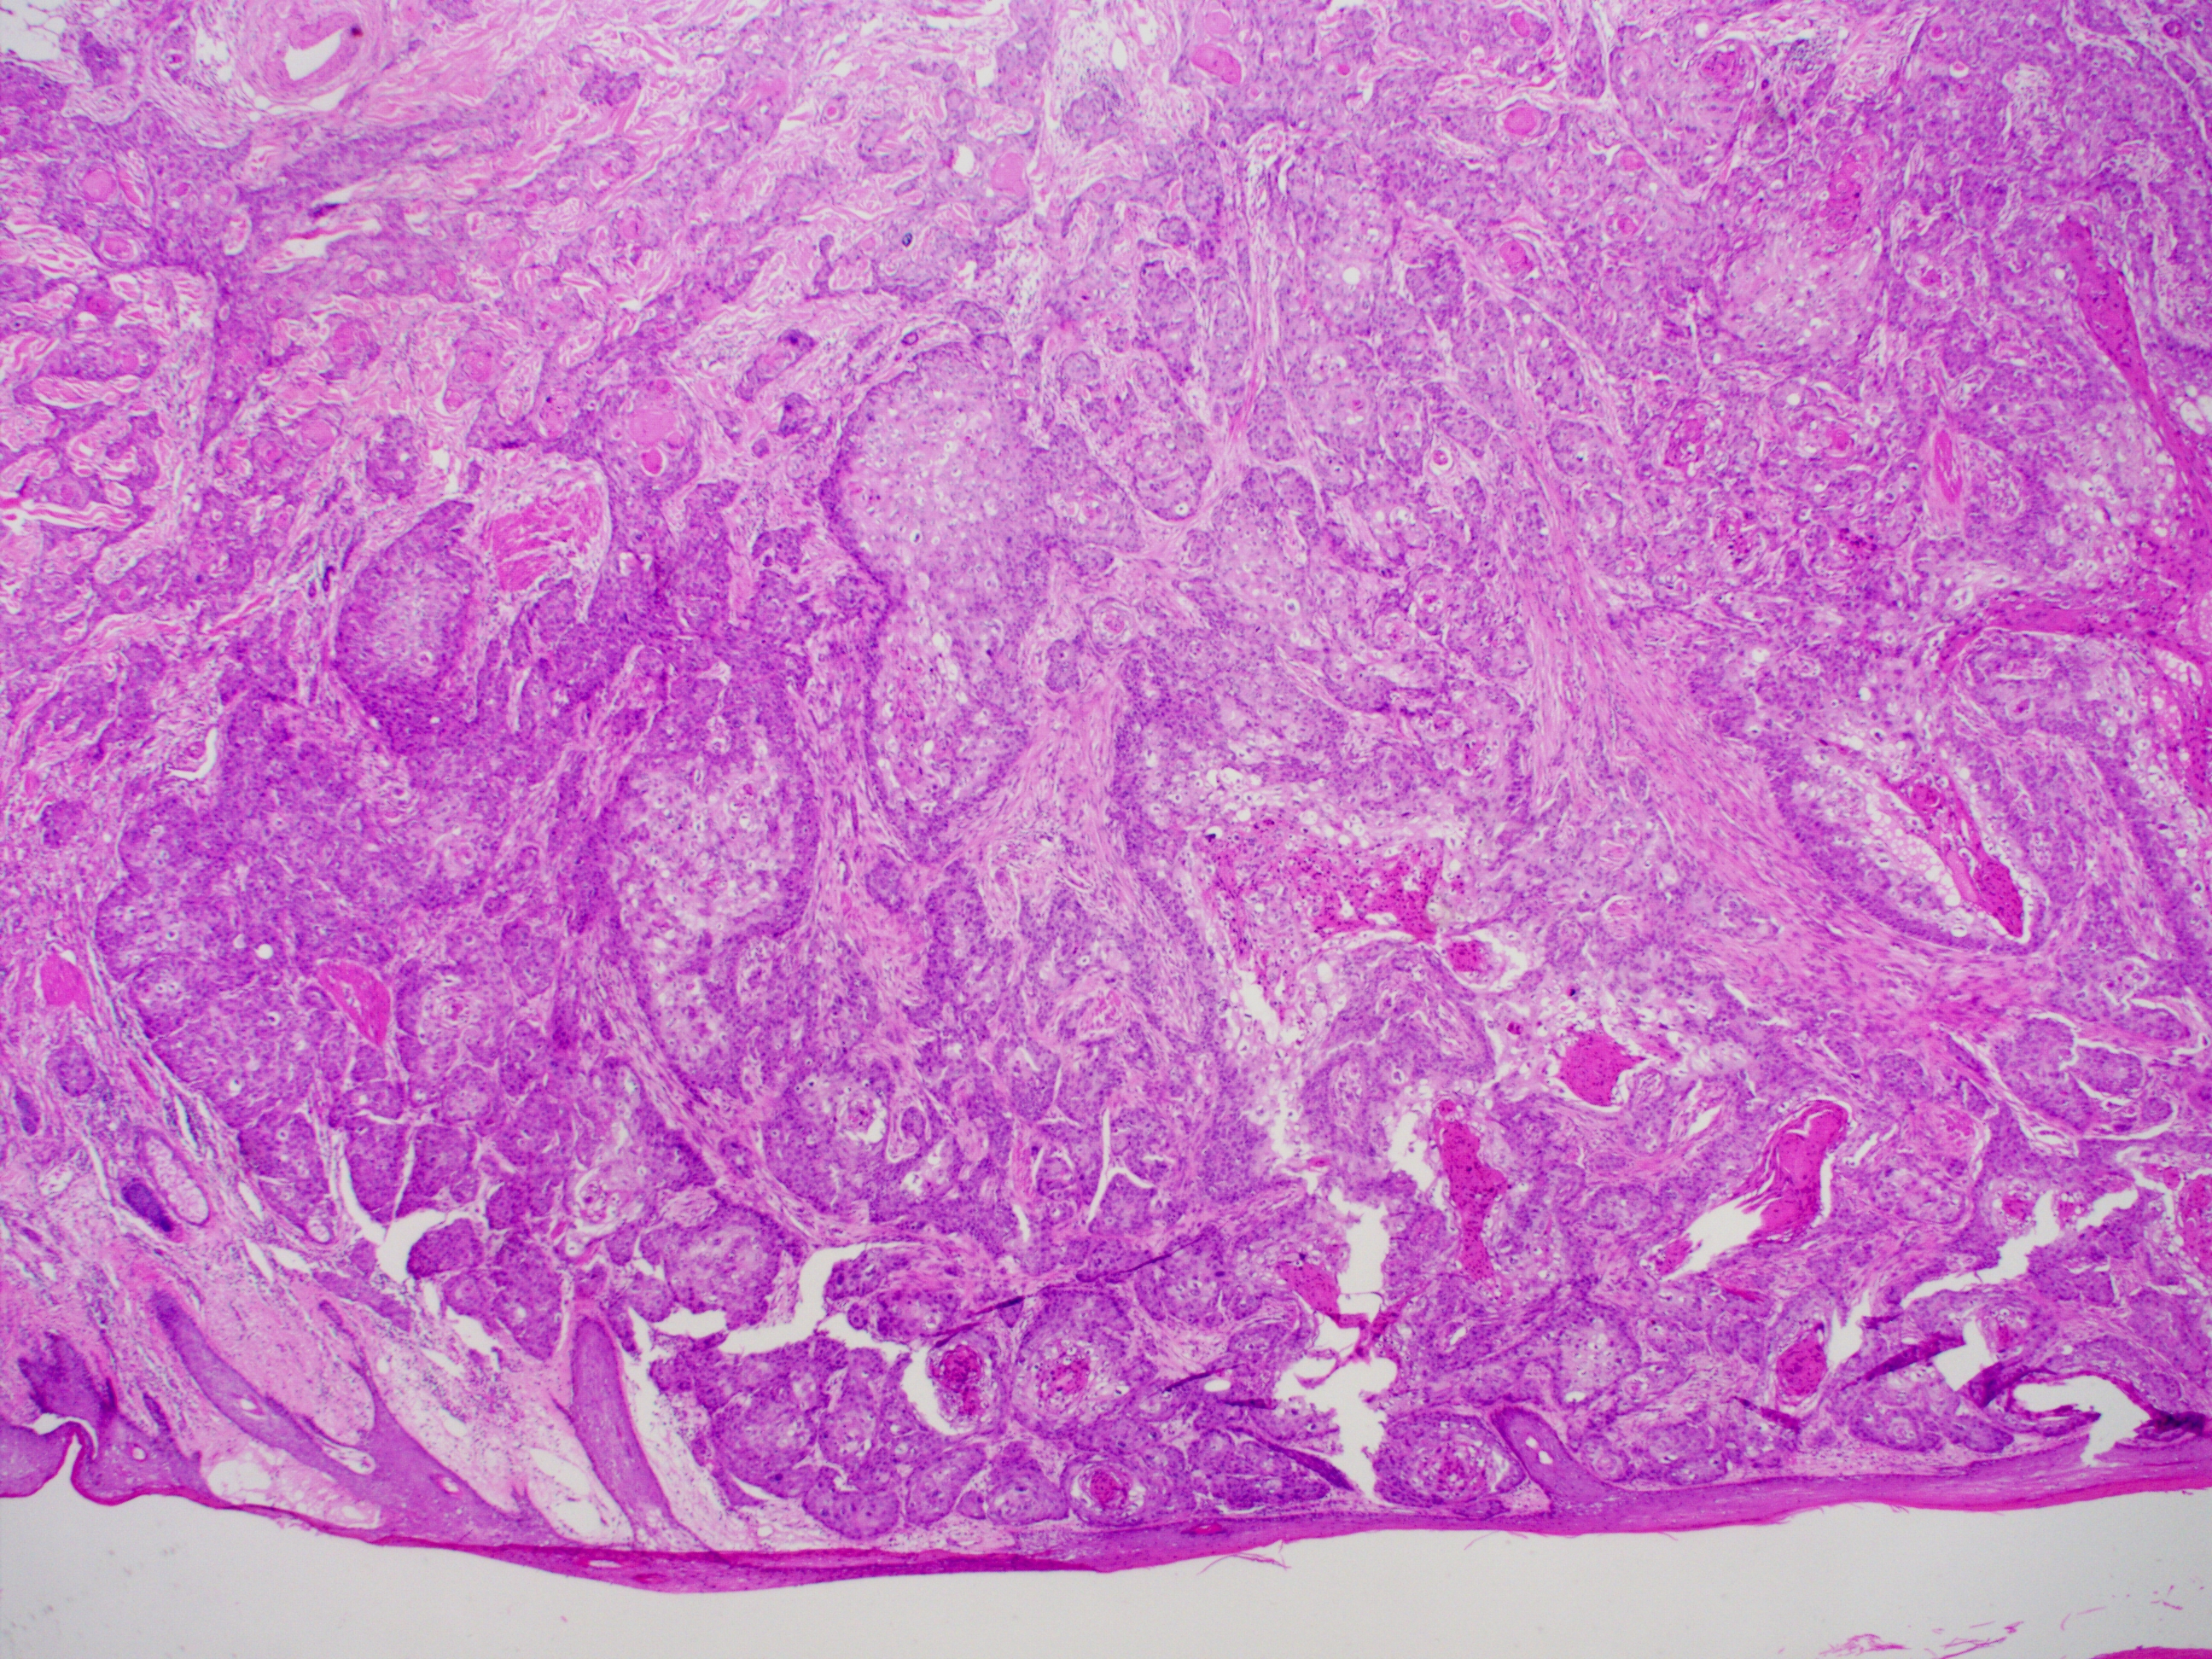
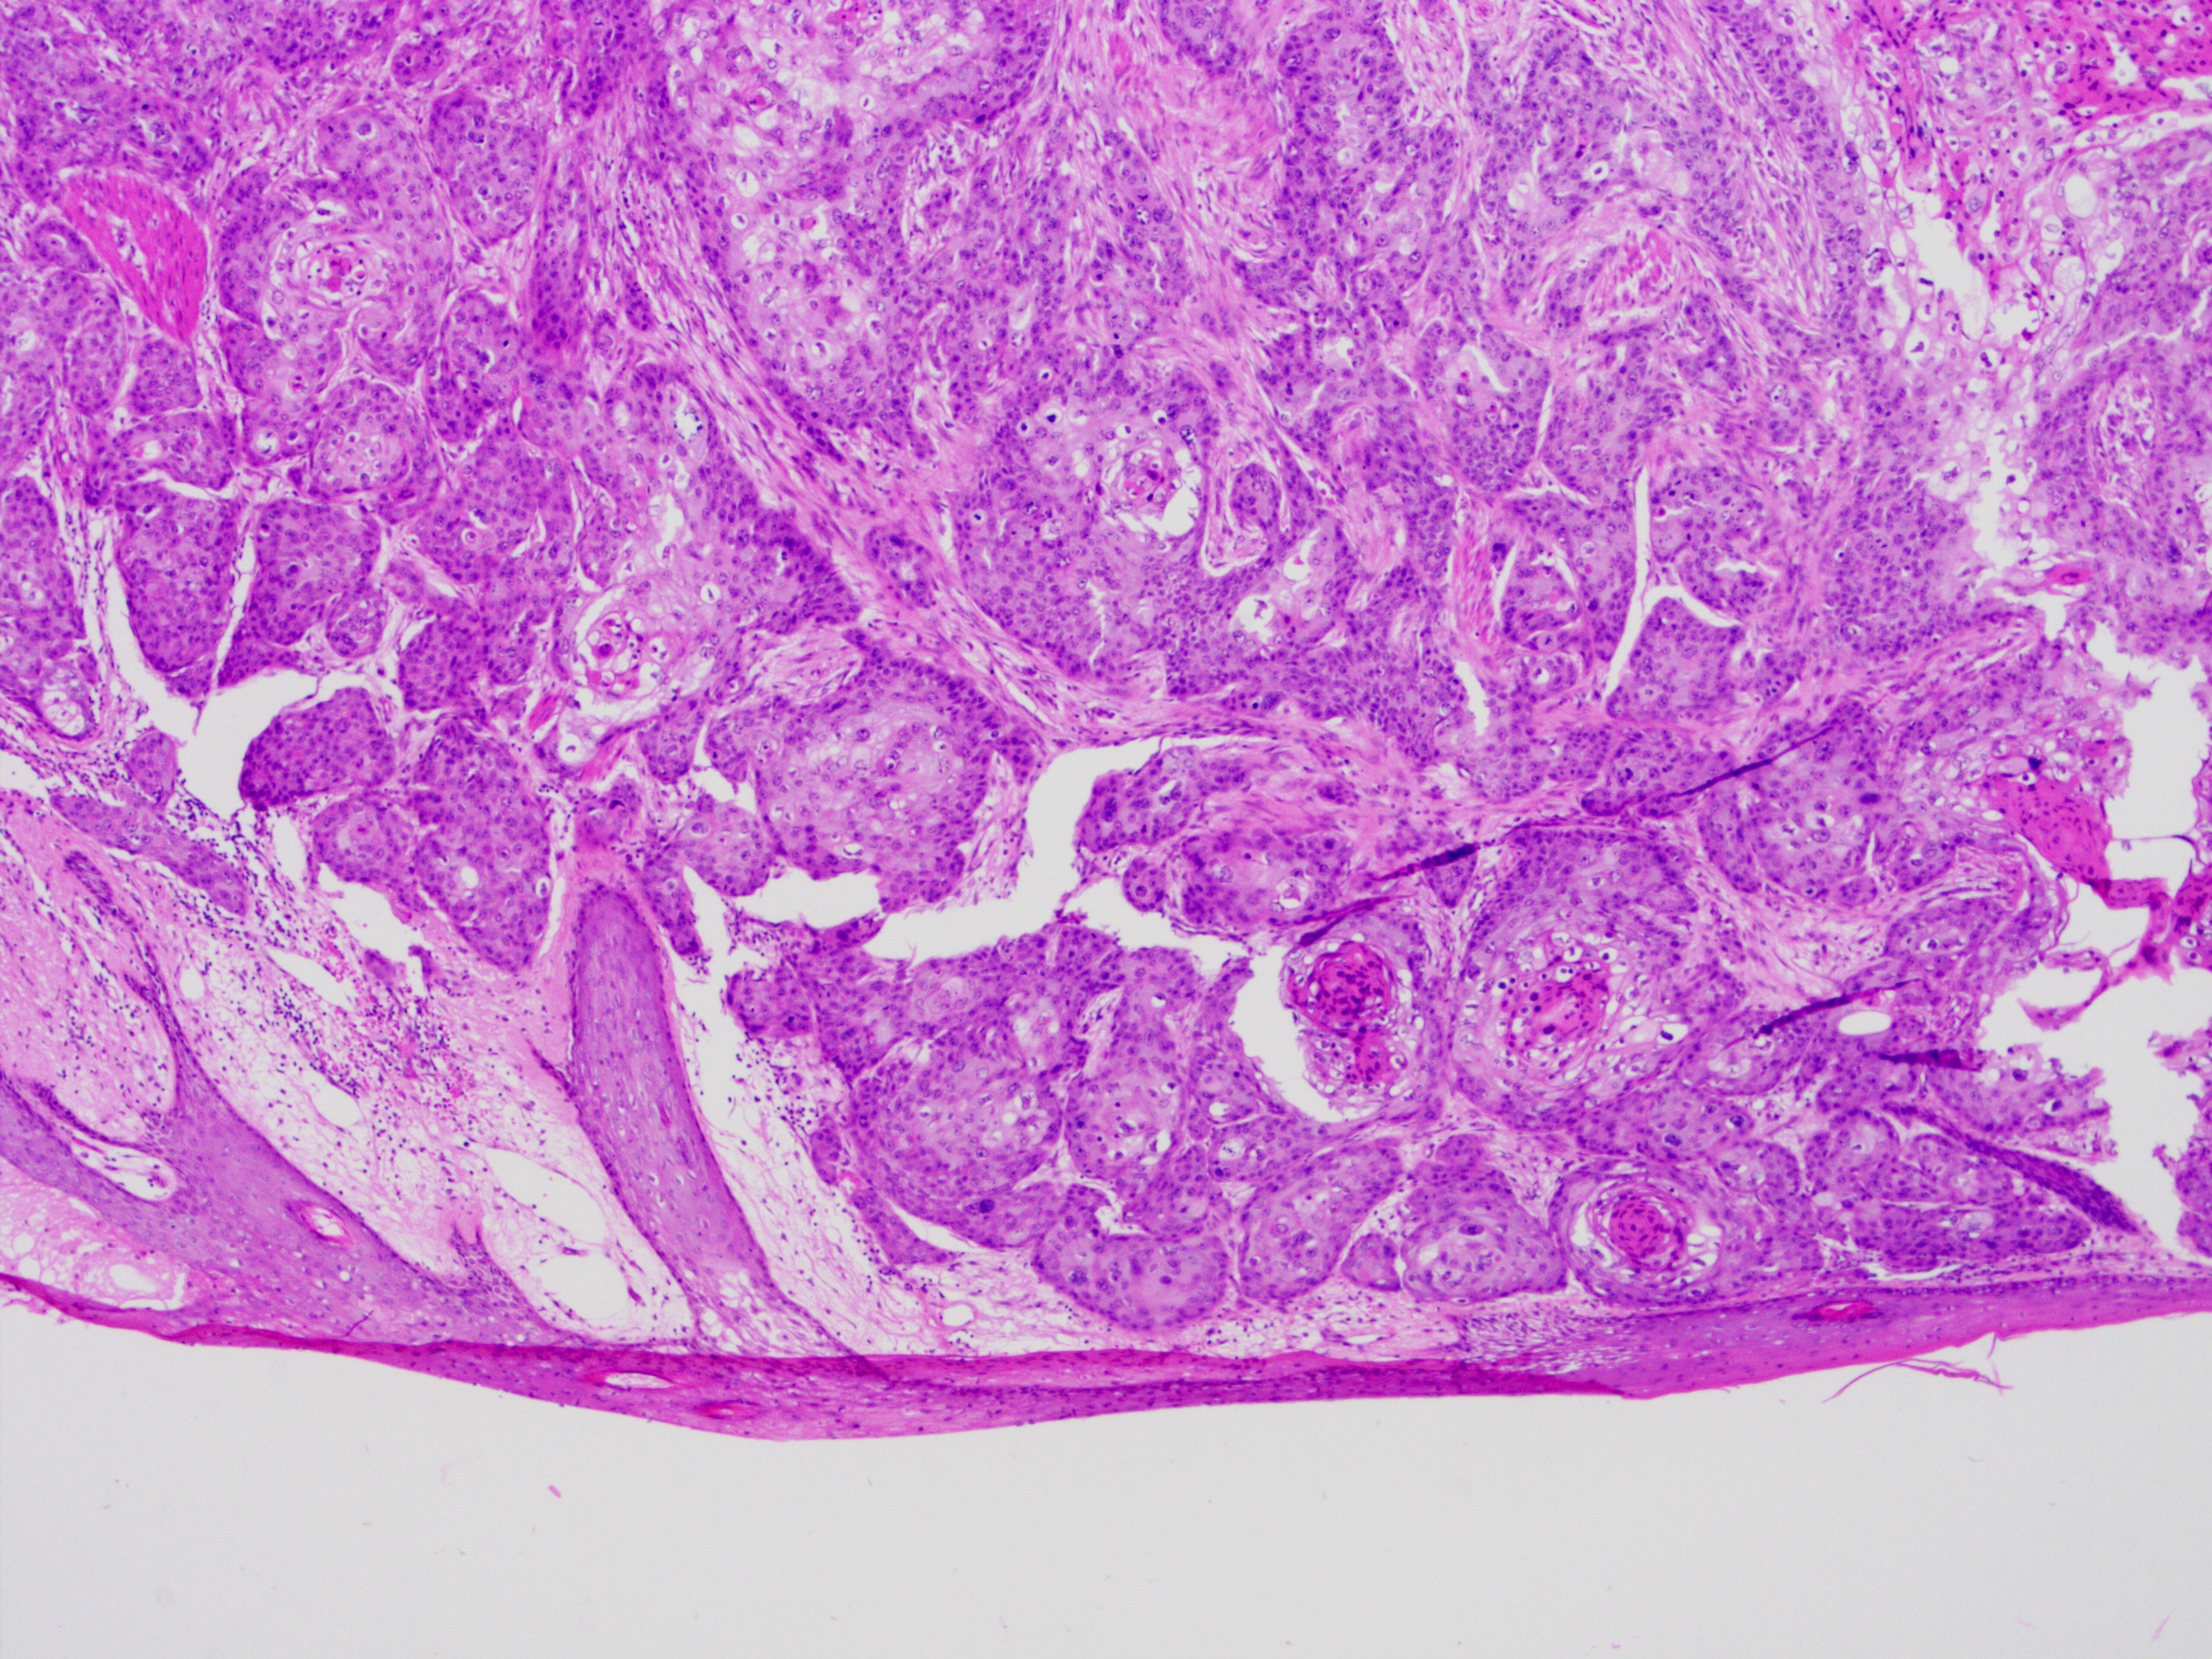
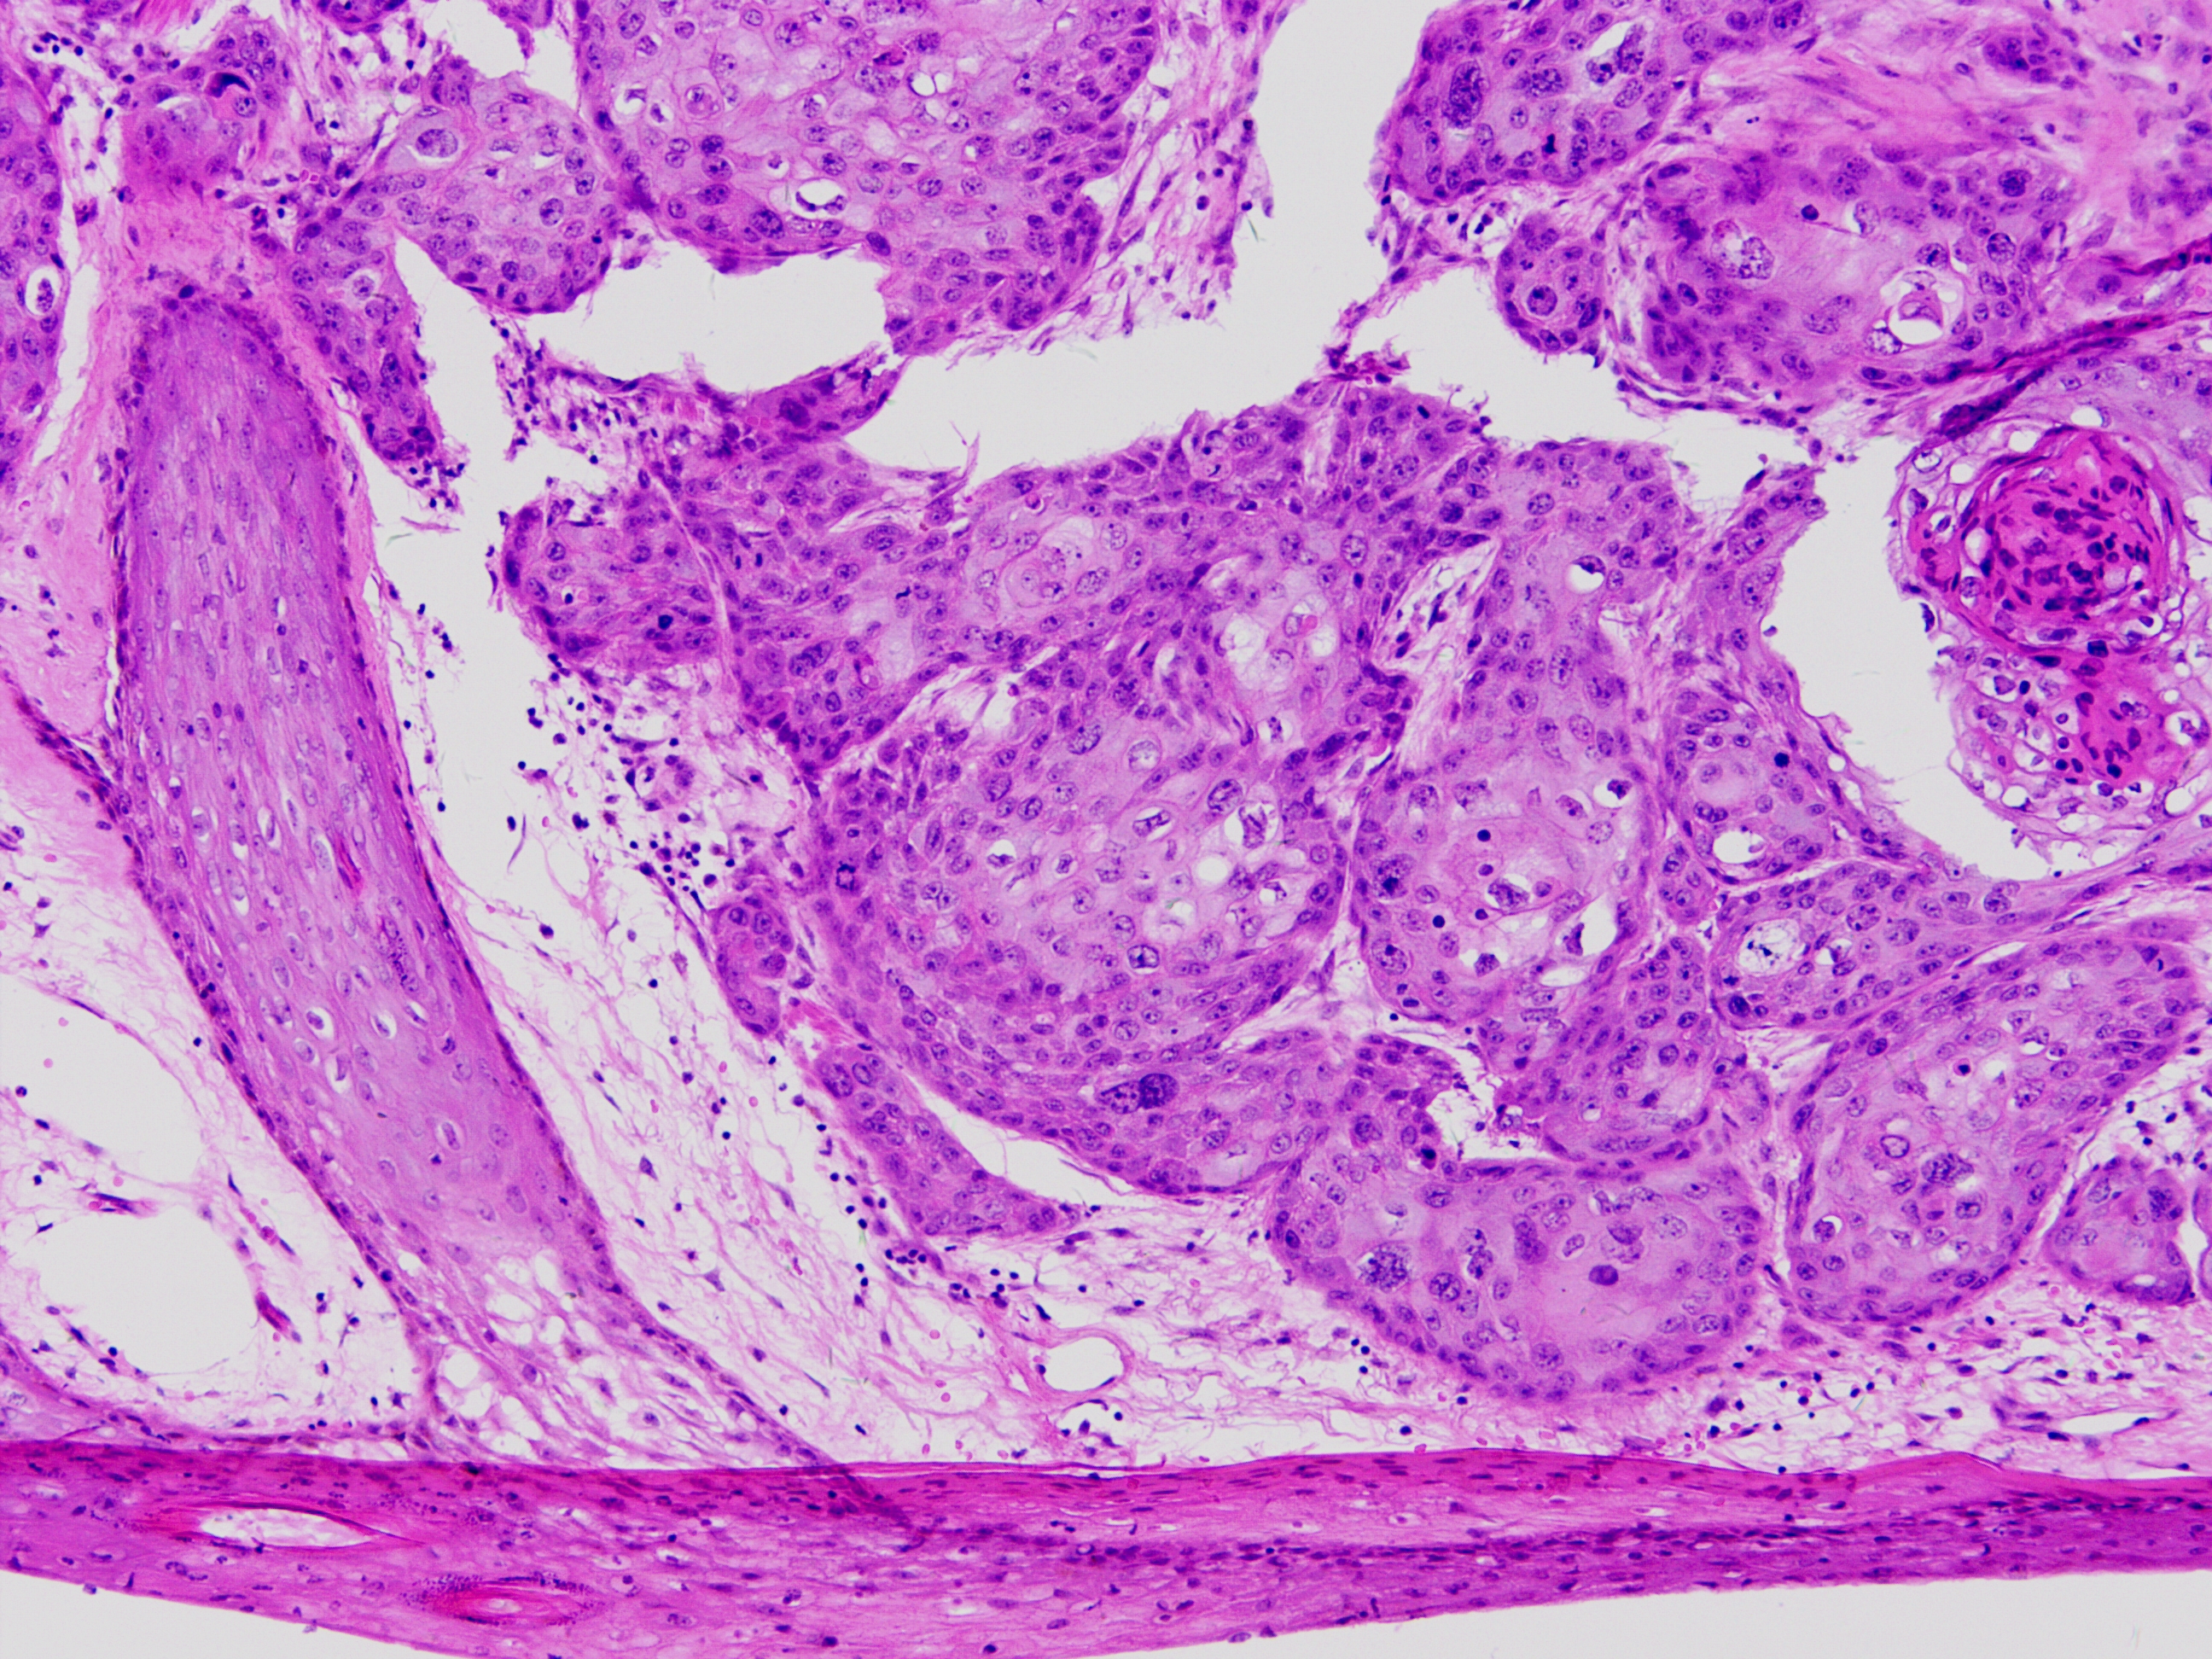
H&E section from the gingiva or jaw showing the lesion with objectives of 2×, 4× and 10×, in that order.
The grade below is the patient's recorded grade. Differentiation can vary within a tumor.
Diagnosis: oral squamous cell carcinoma
Tumor differentiation: moderately differentiated